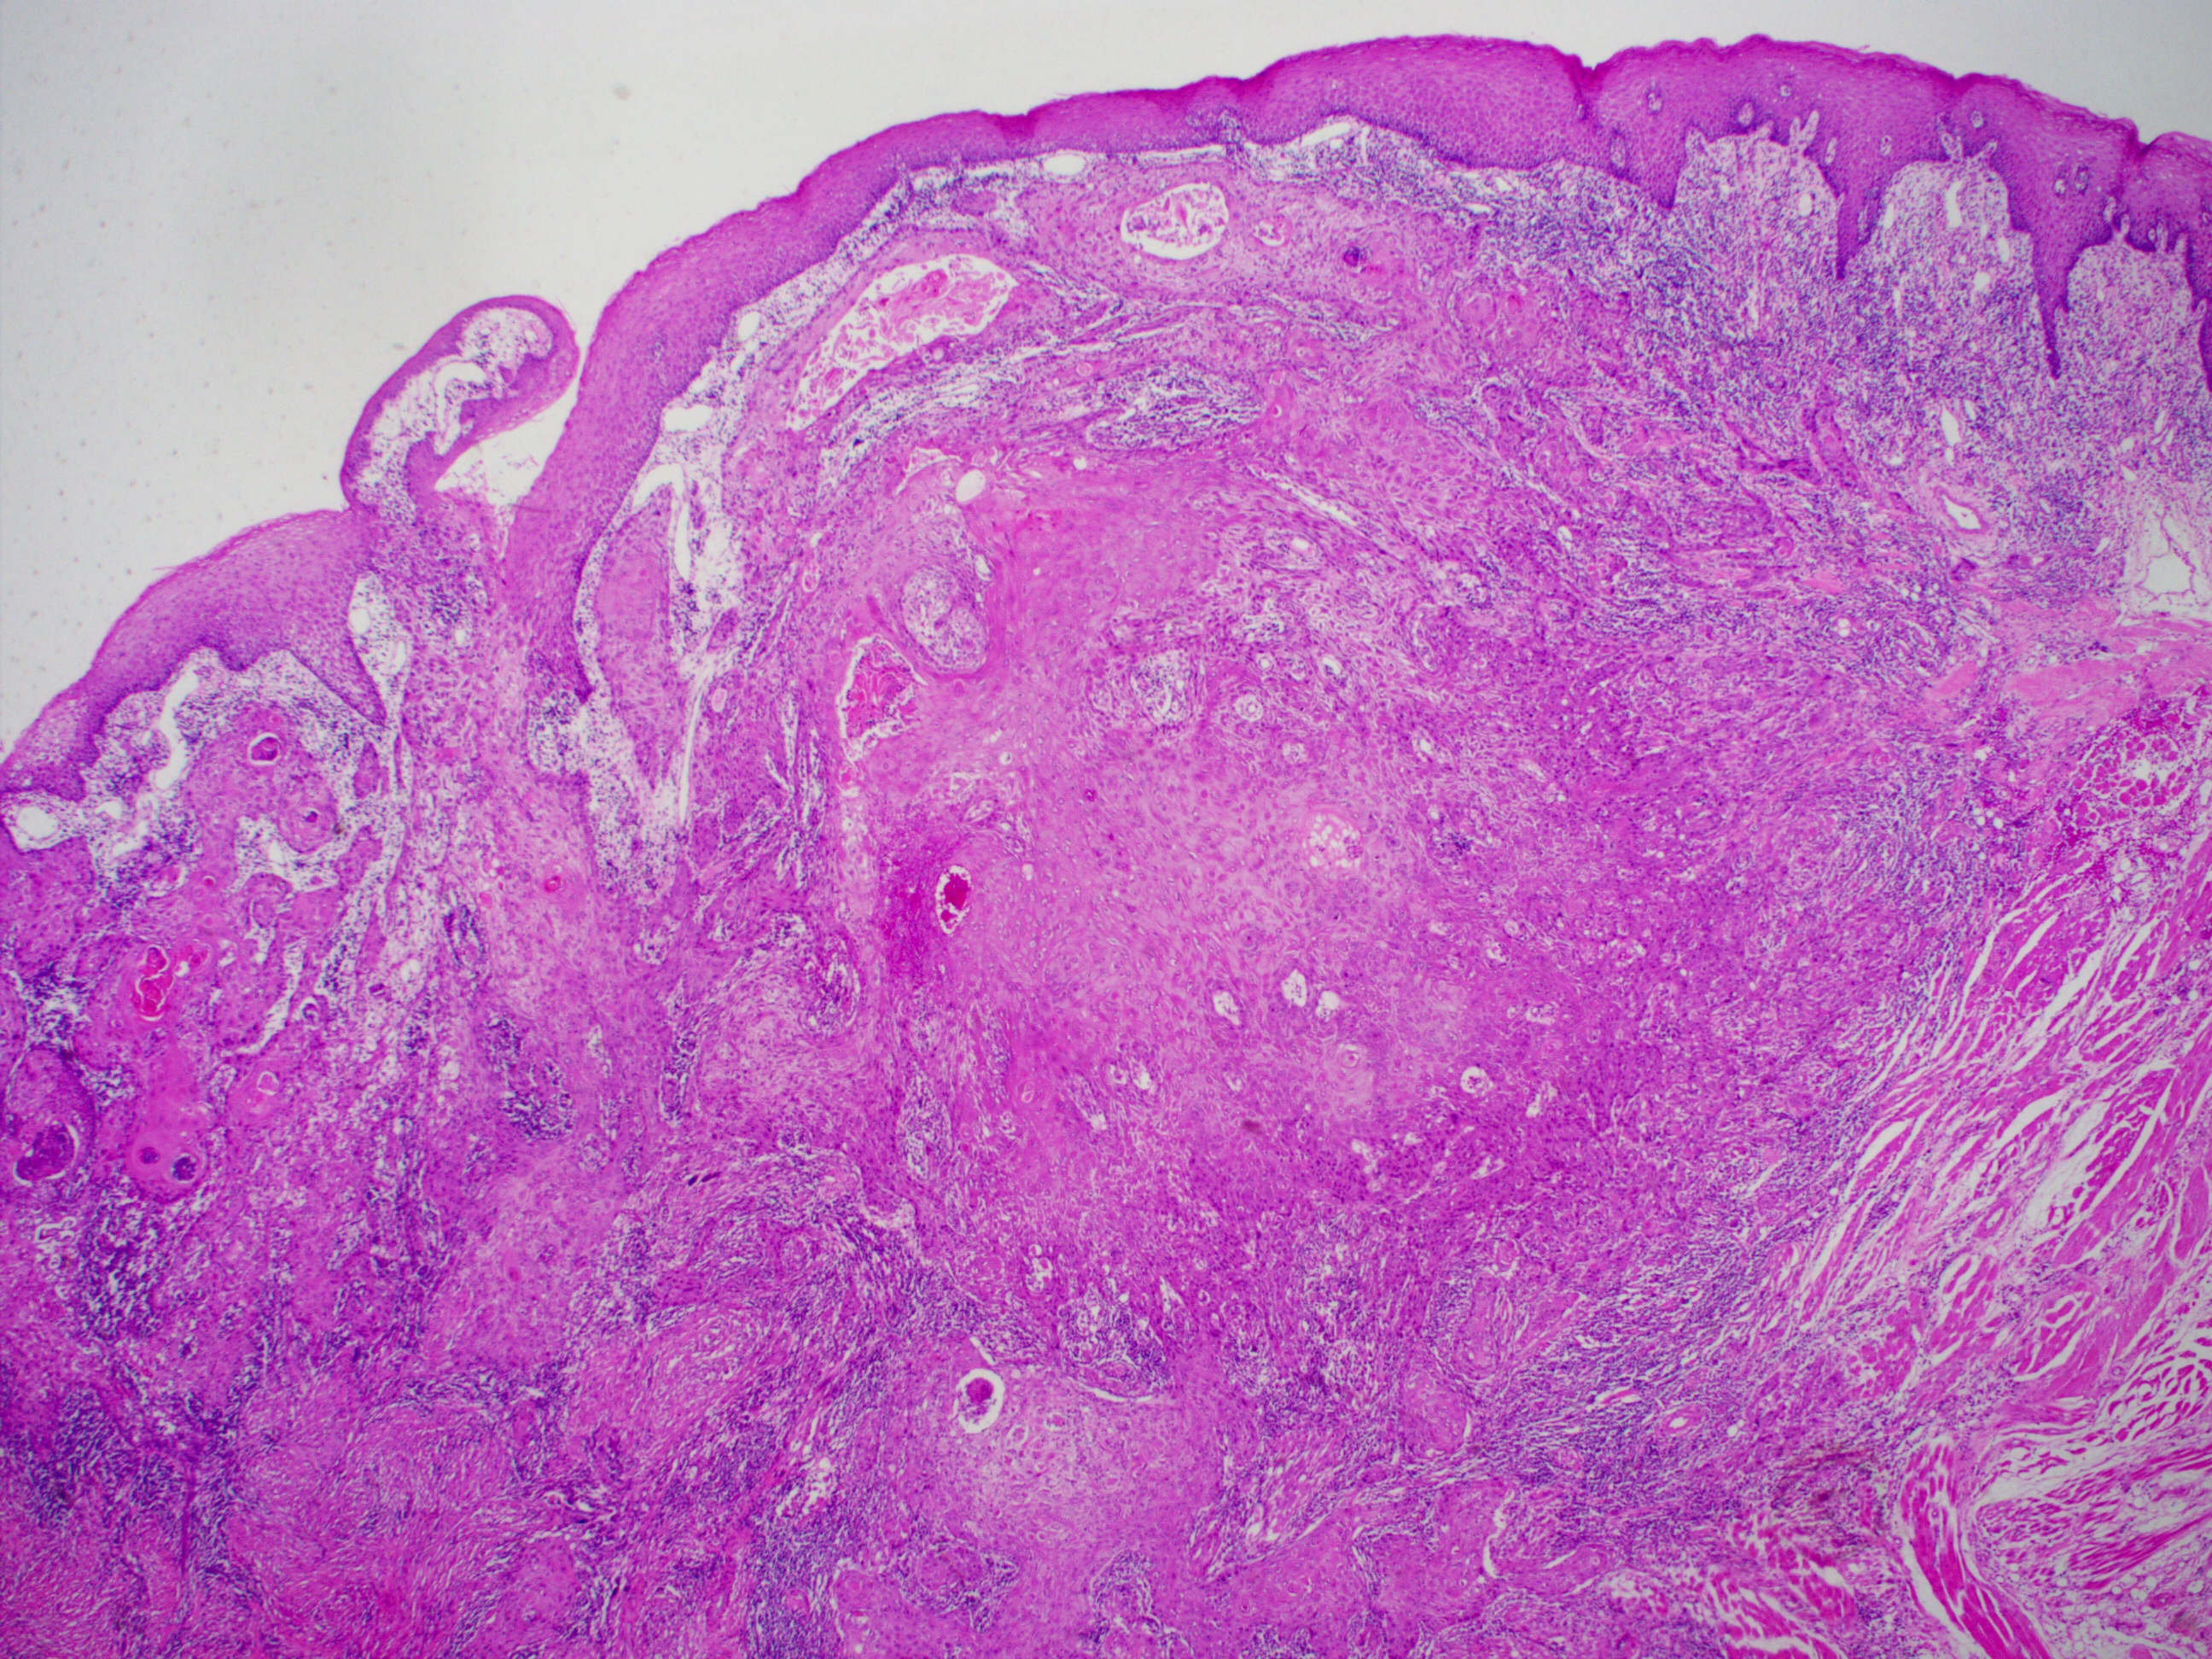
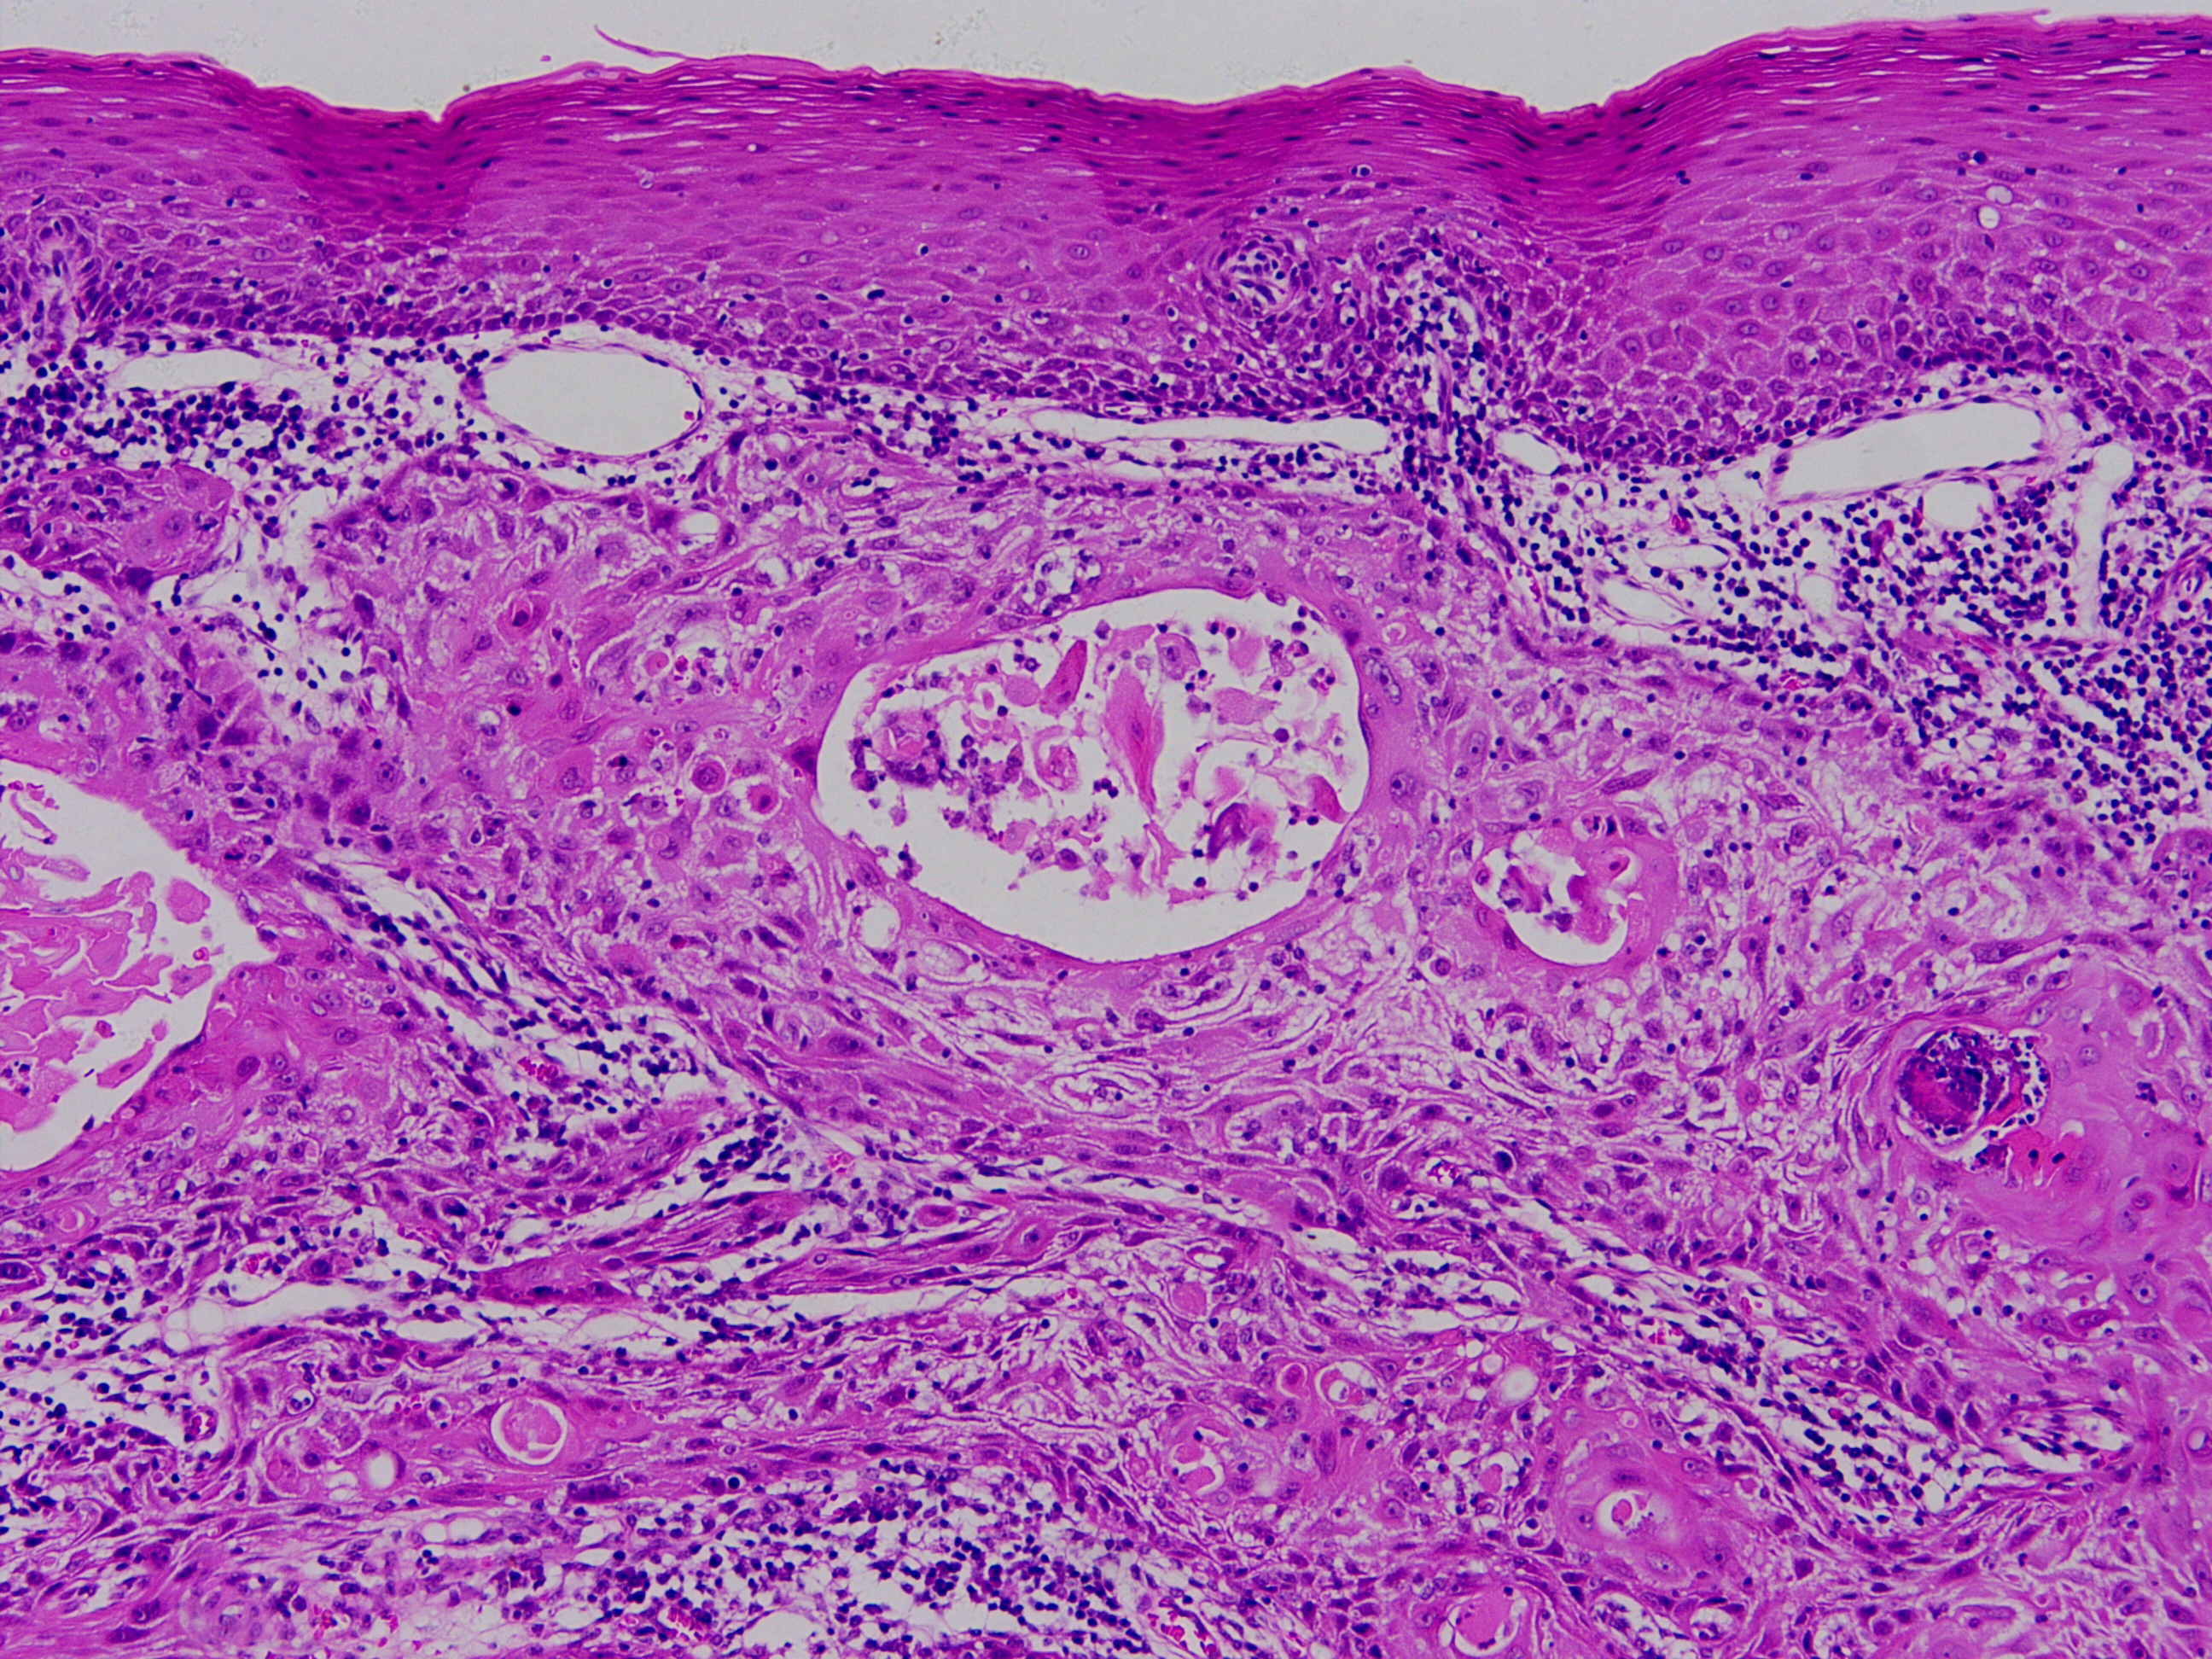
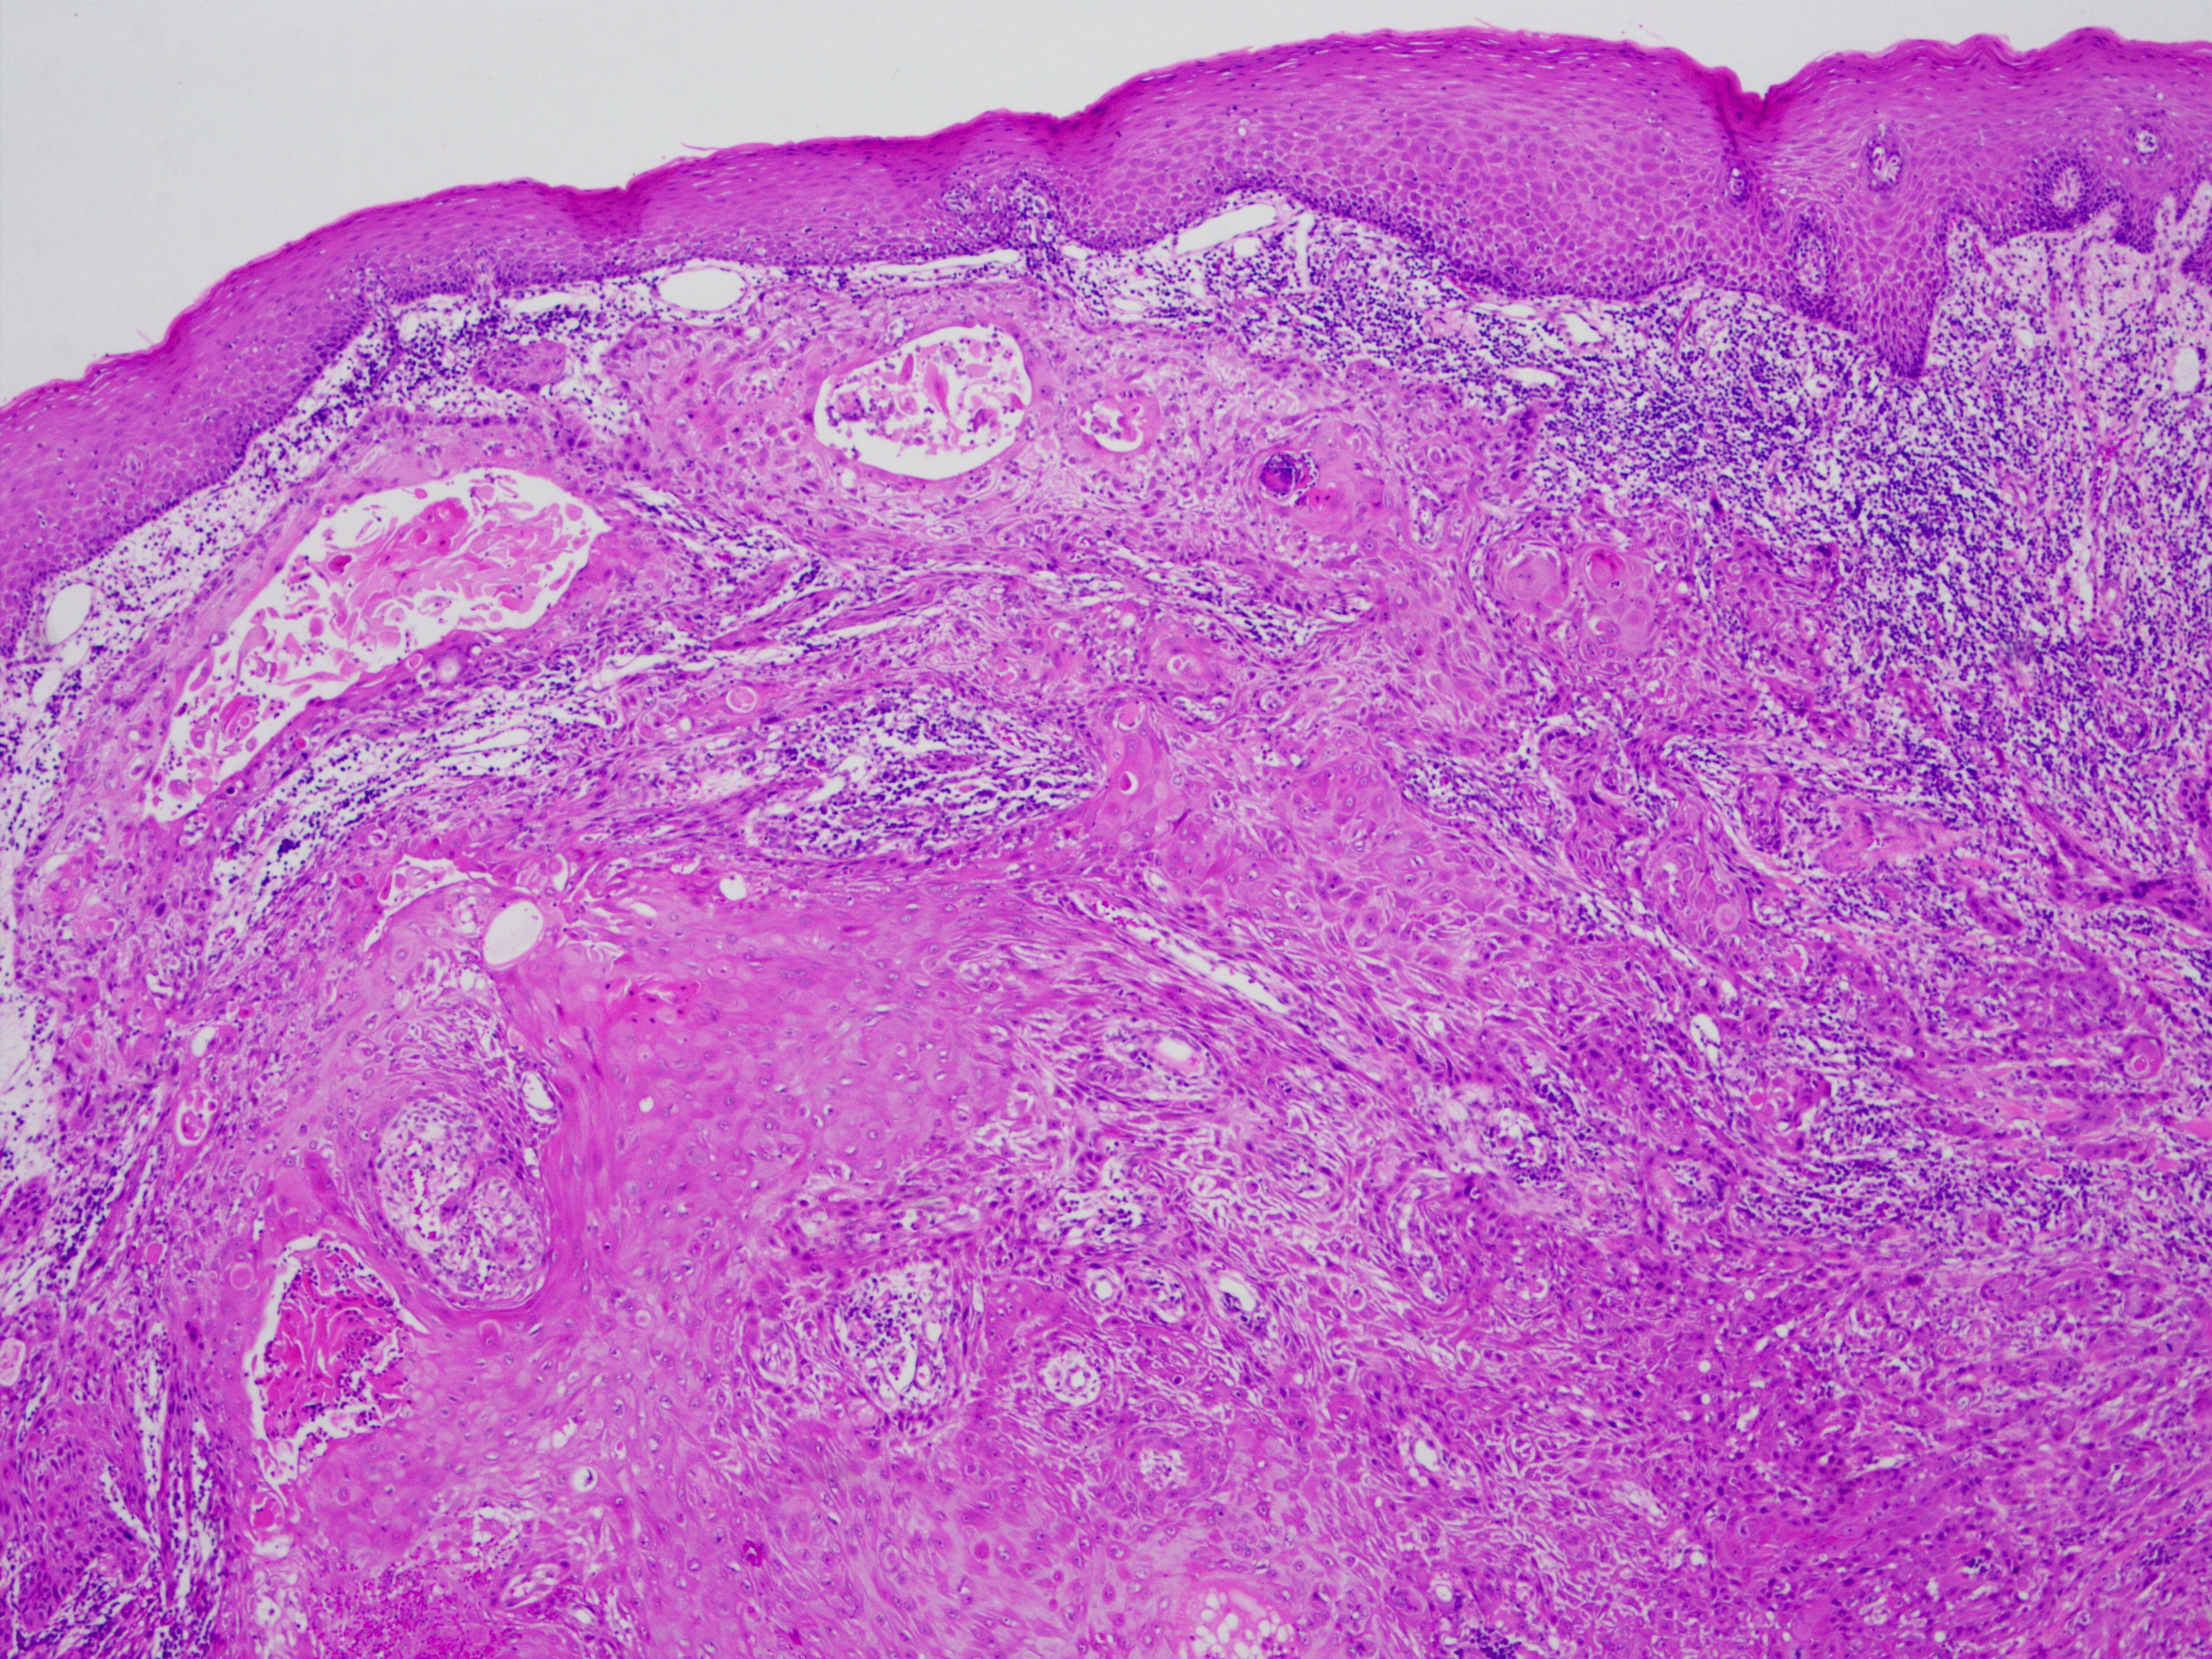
Light microscopy, hematoxylin and eosin stain, tissue from the tongue. In view is the lesion at original magnifications of x20, x100 and x40, in that order.
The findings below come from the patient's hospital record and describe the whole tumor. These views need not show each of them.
Diagnosis: squamous cell carcinoma
Differentiation: moderately differentiated
Vascular invasion: not recorded
Perineural invasion: not recorded
Metastasis to head and neck lymph nodes: not recorded
Resection margin: negative